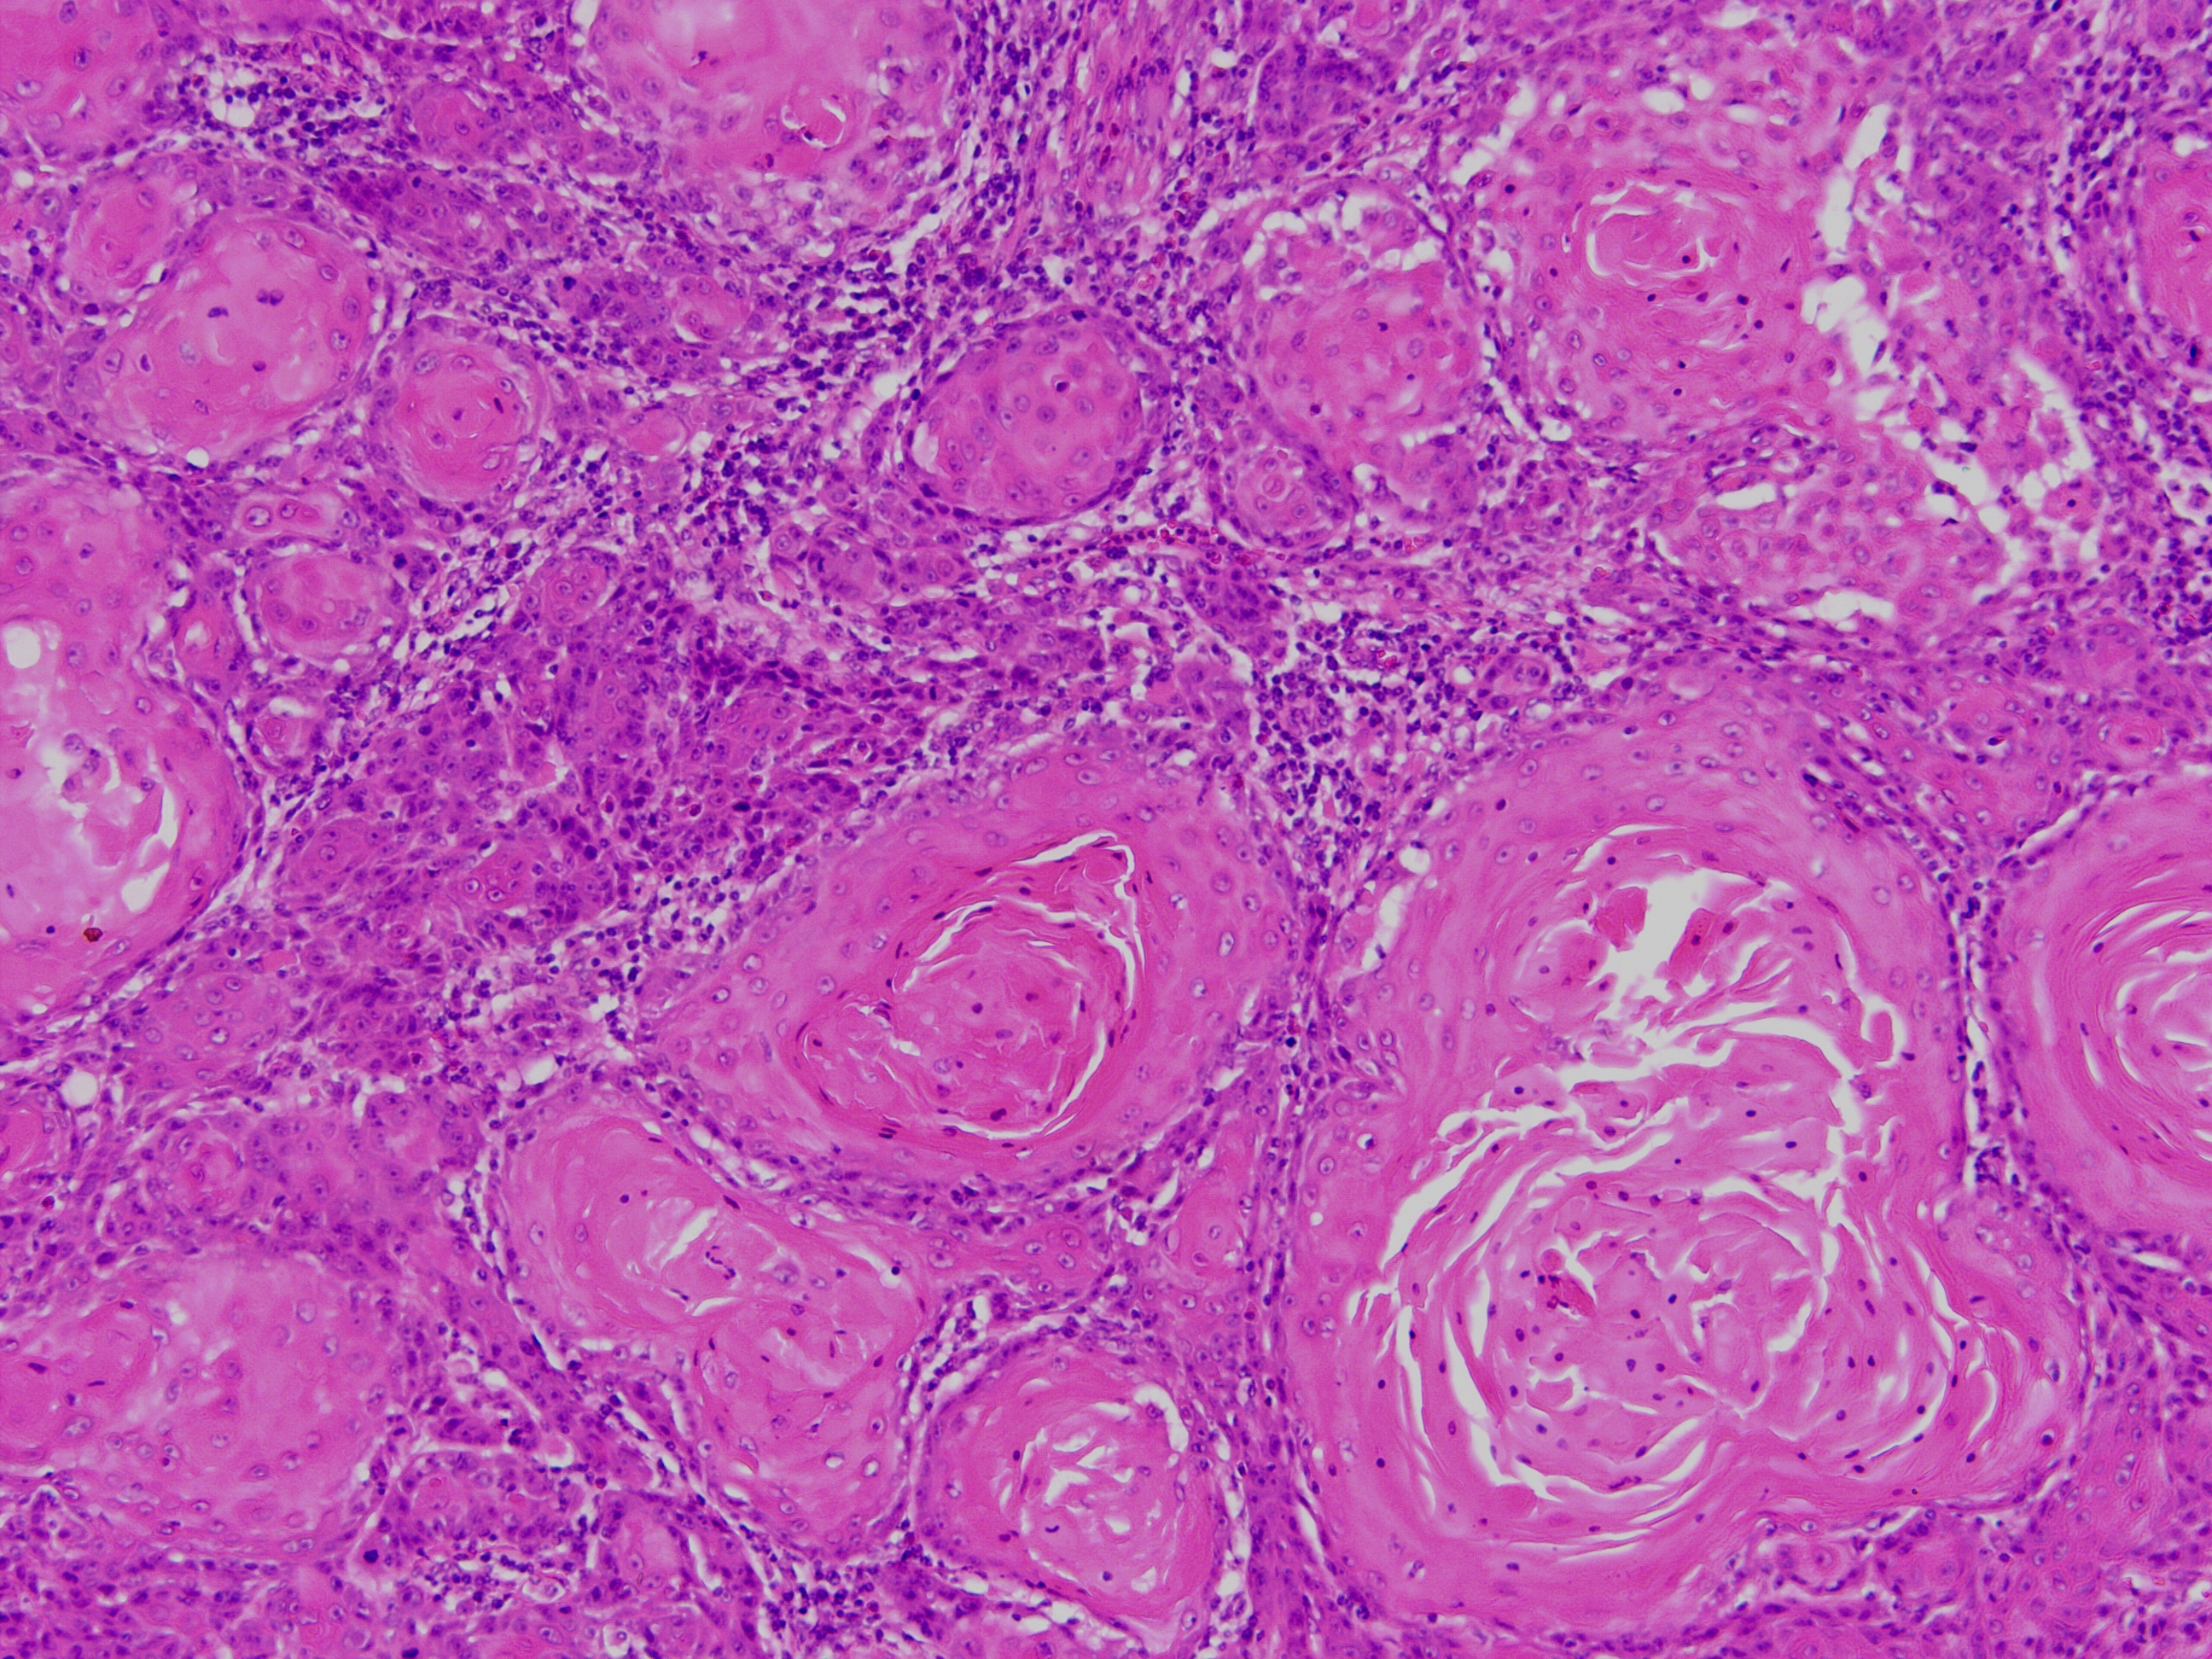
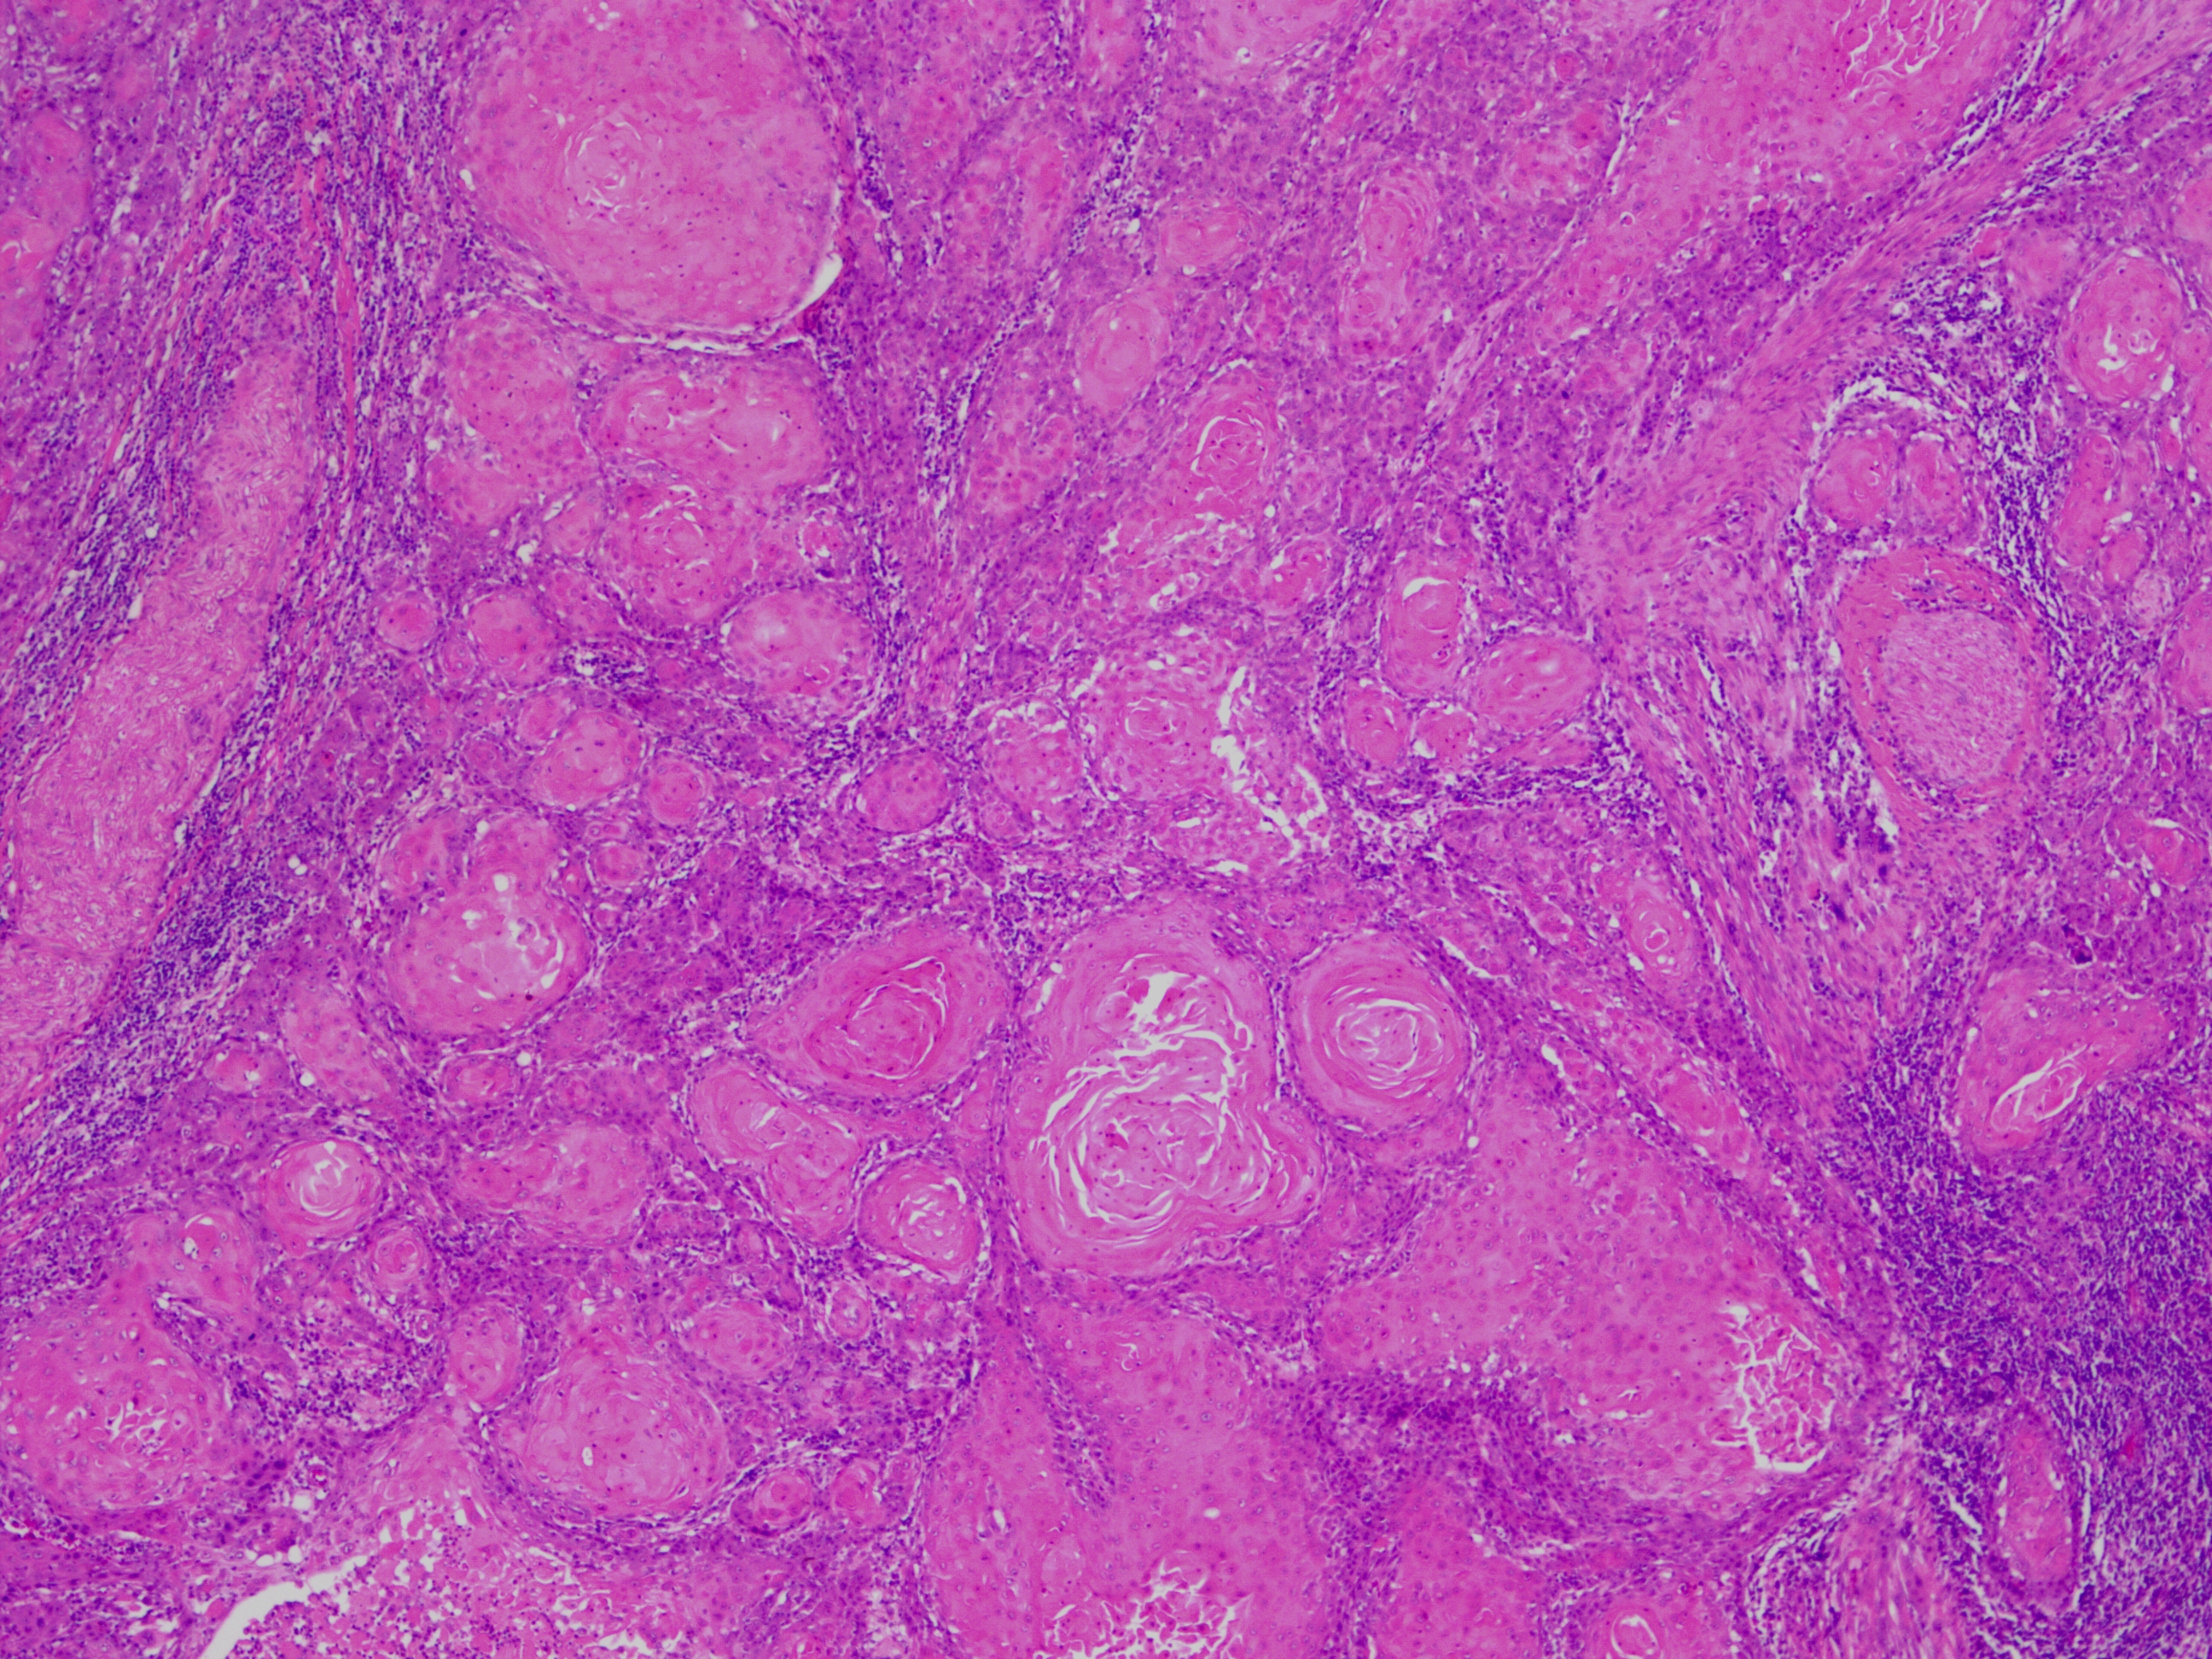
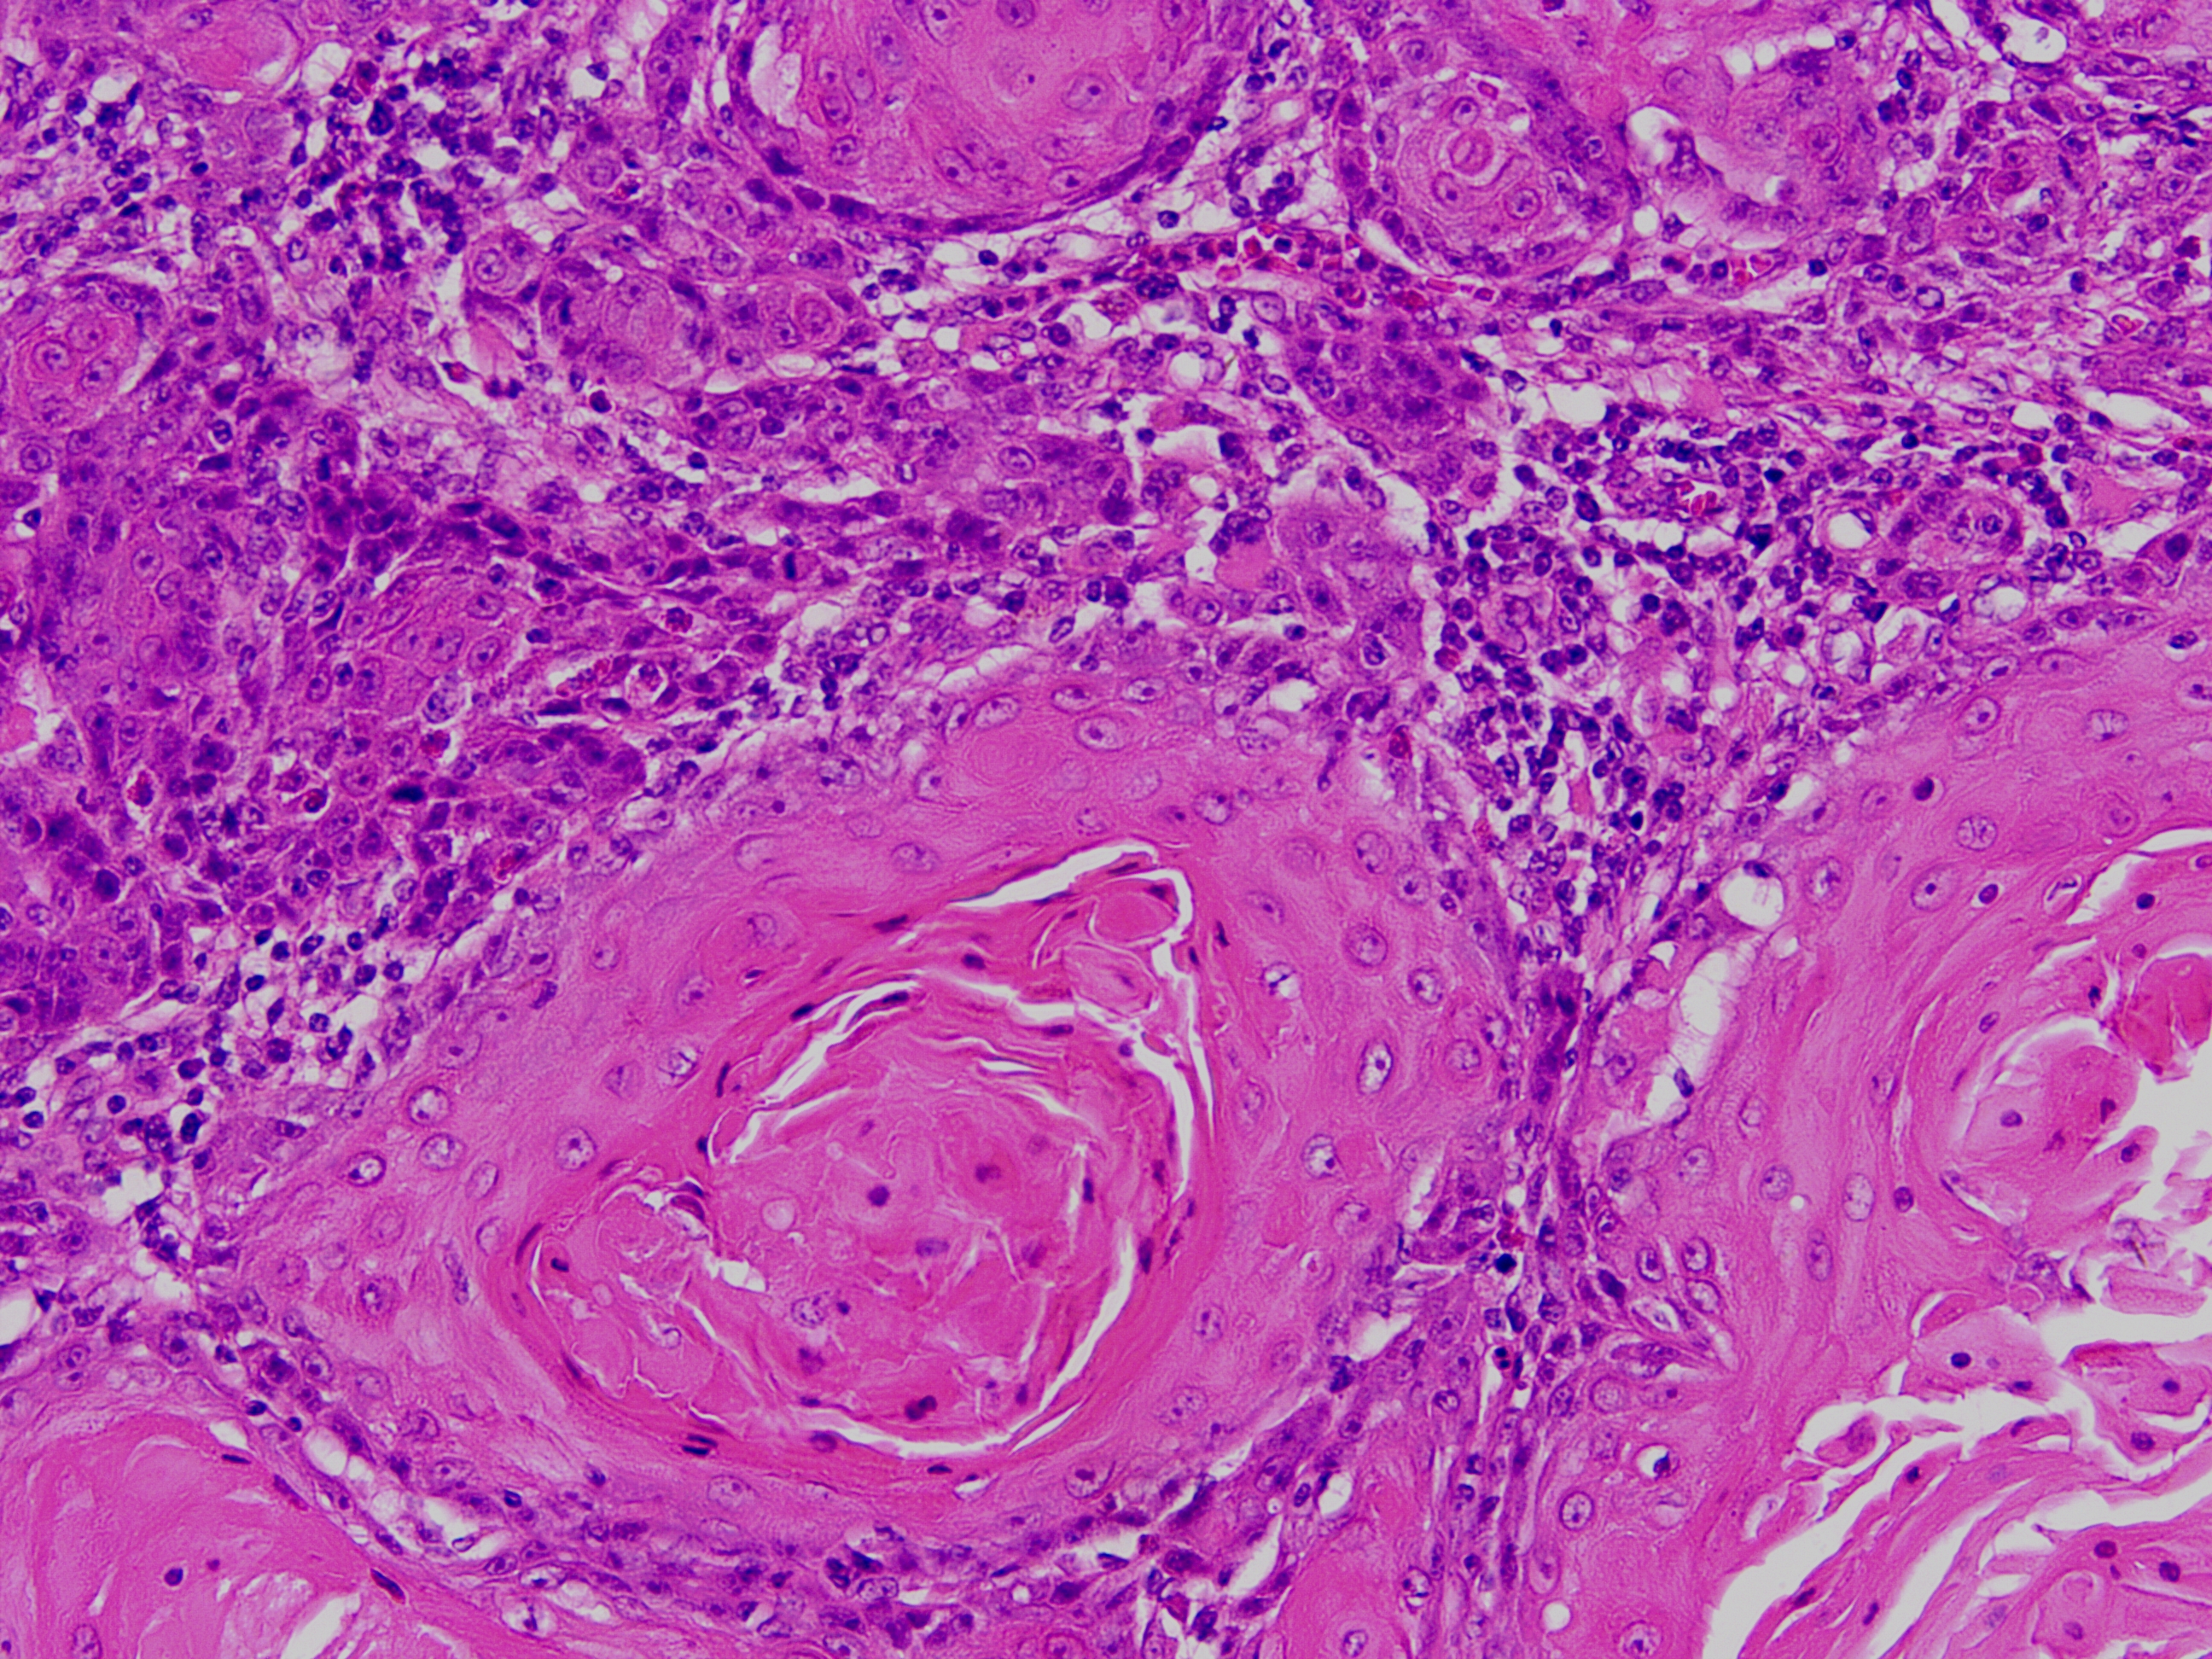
Light microscopy, hematoxylin and eosin stain, tissue from the tongue. In view is the central part of the tumor at original magnifications of x100, x40 and x200, in that order.
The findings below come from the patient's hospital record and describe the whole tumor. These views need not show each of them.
Diagnosis: oral squamous cell carcinoma
Tumor differentiation: well differentiated
Intravascular tumor emboli: recorded
Perineural invasion: not recorded
Regional lymph node metastasis: recorded
Resection margin: clear of tumor